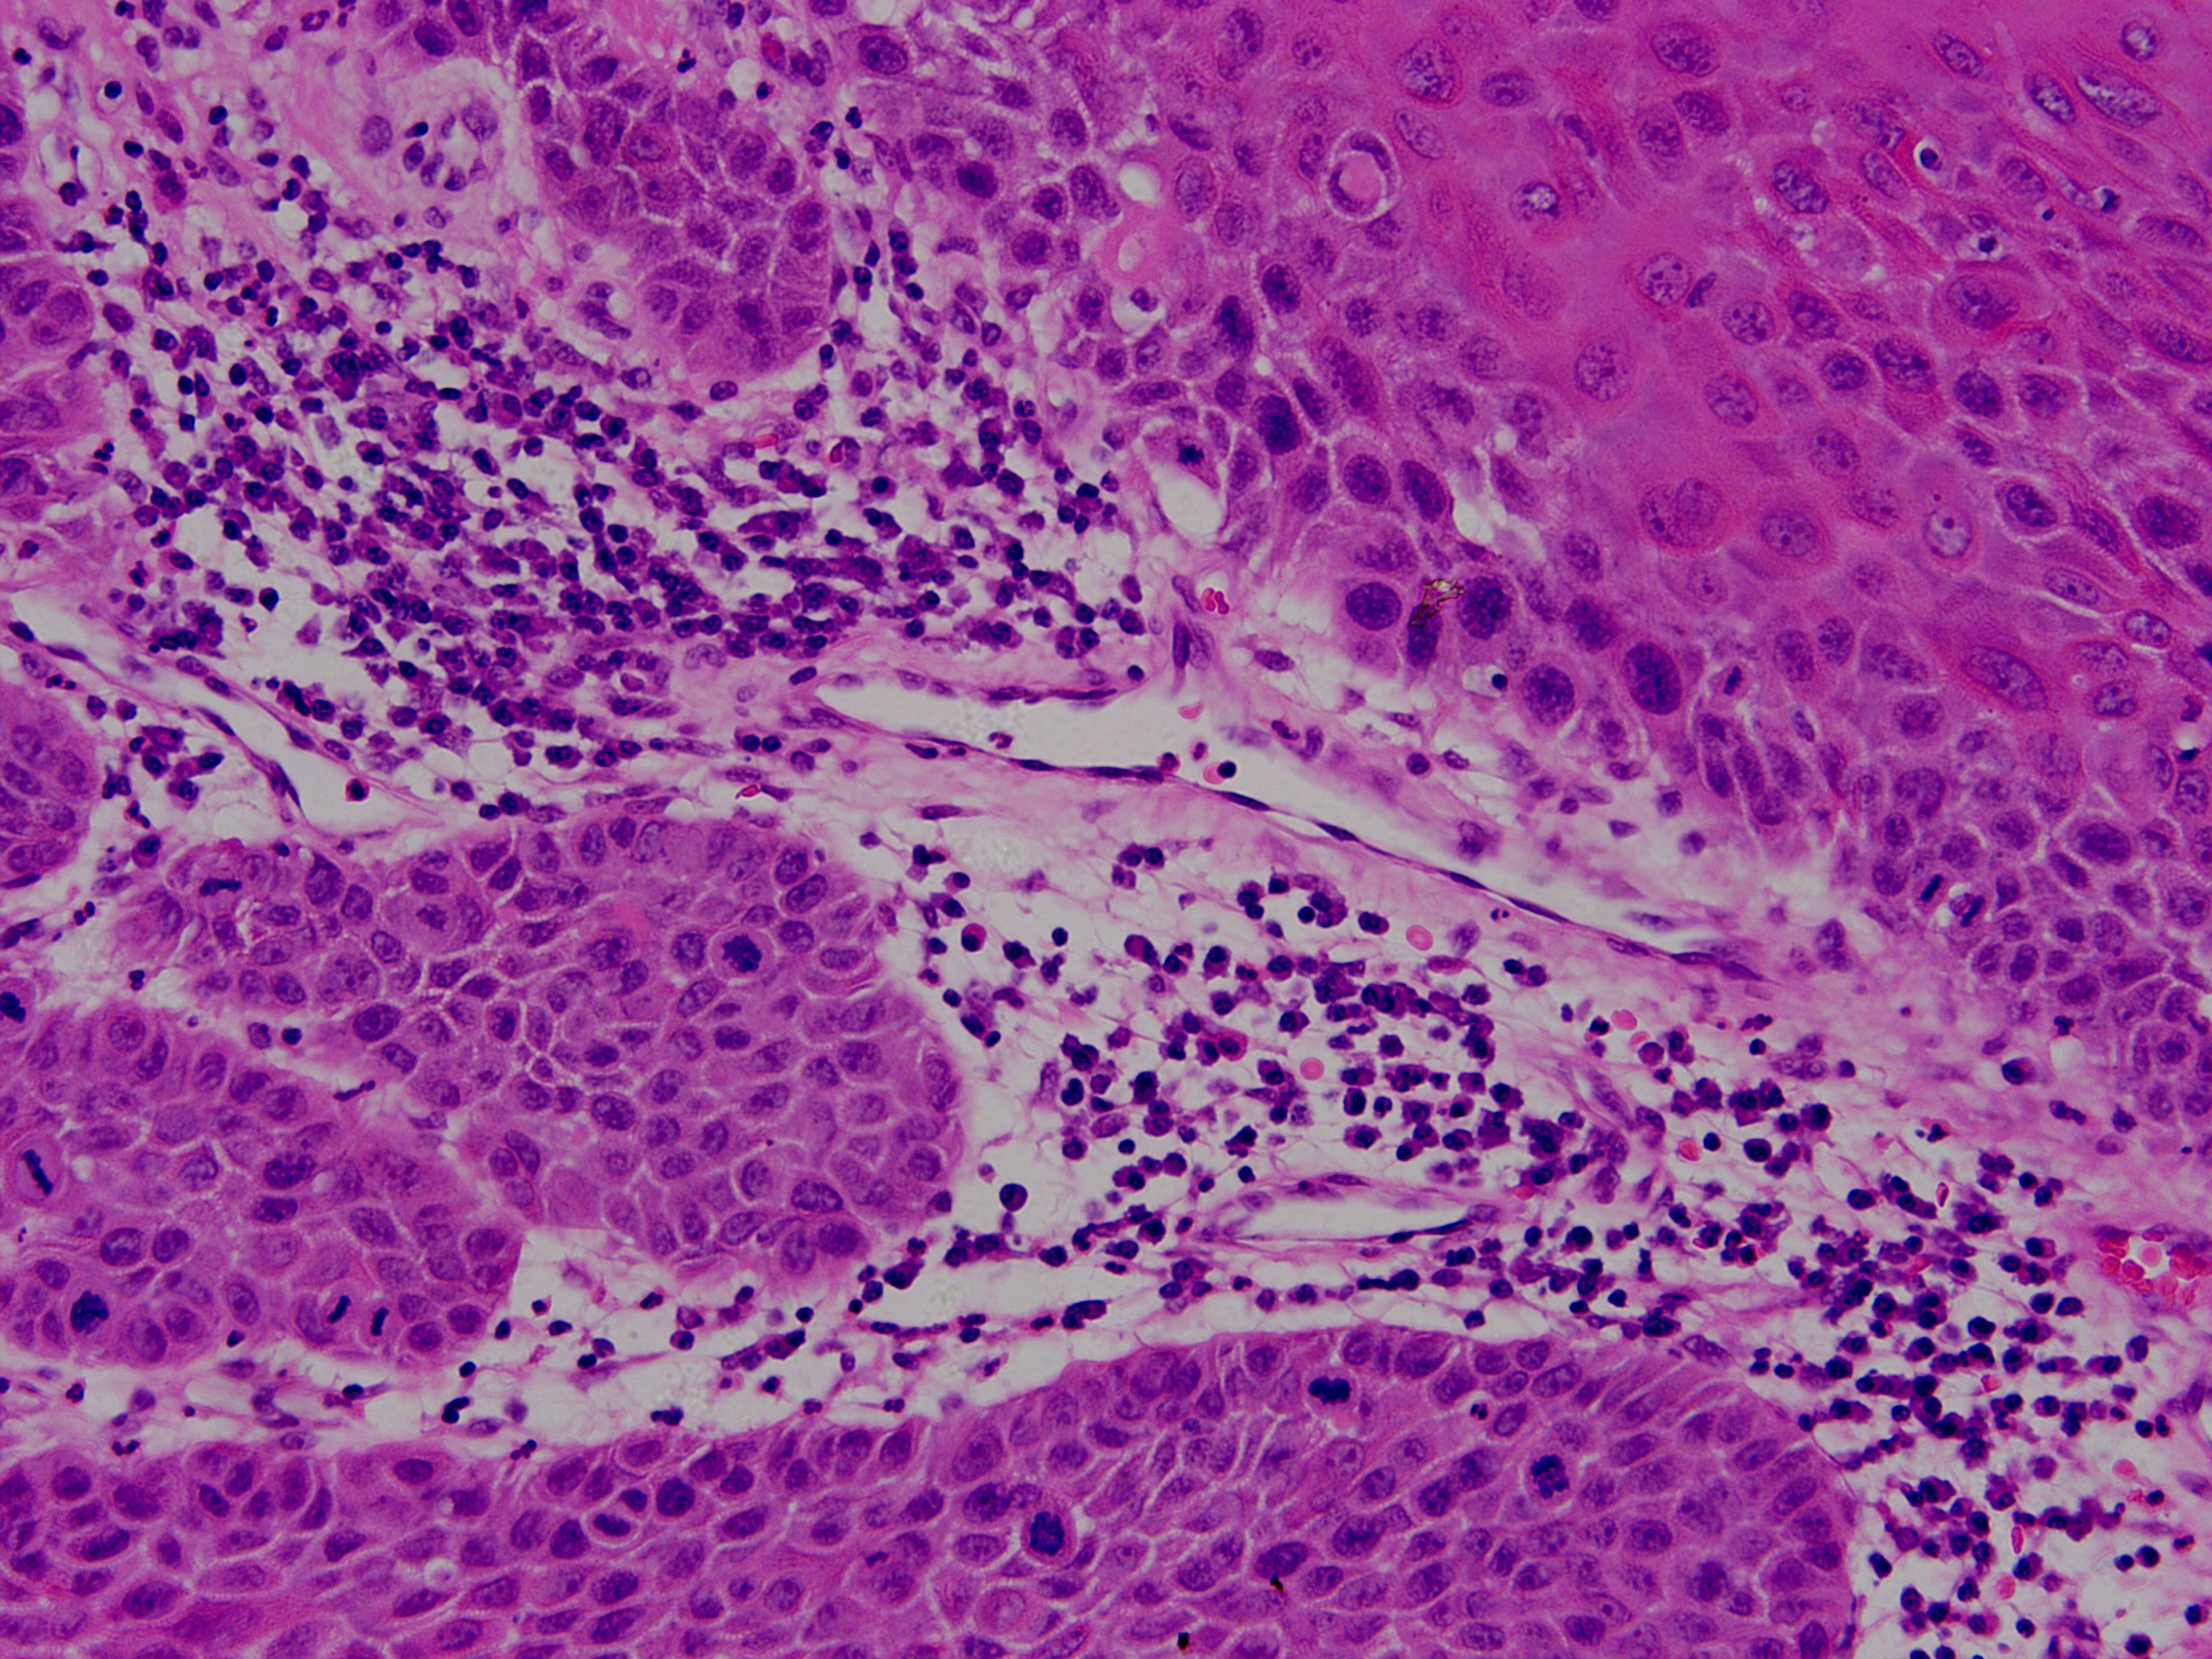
Figure 1. H&E, 20× objective.
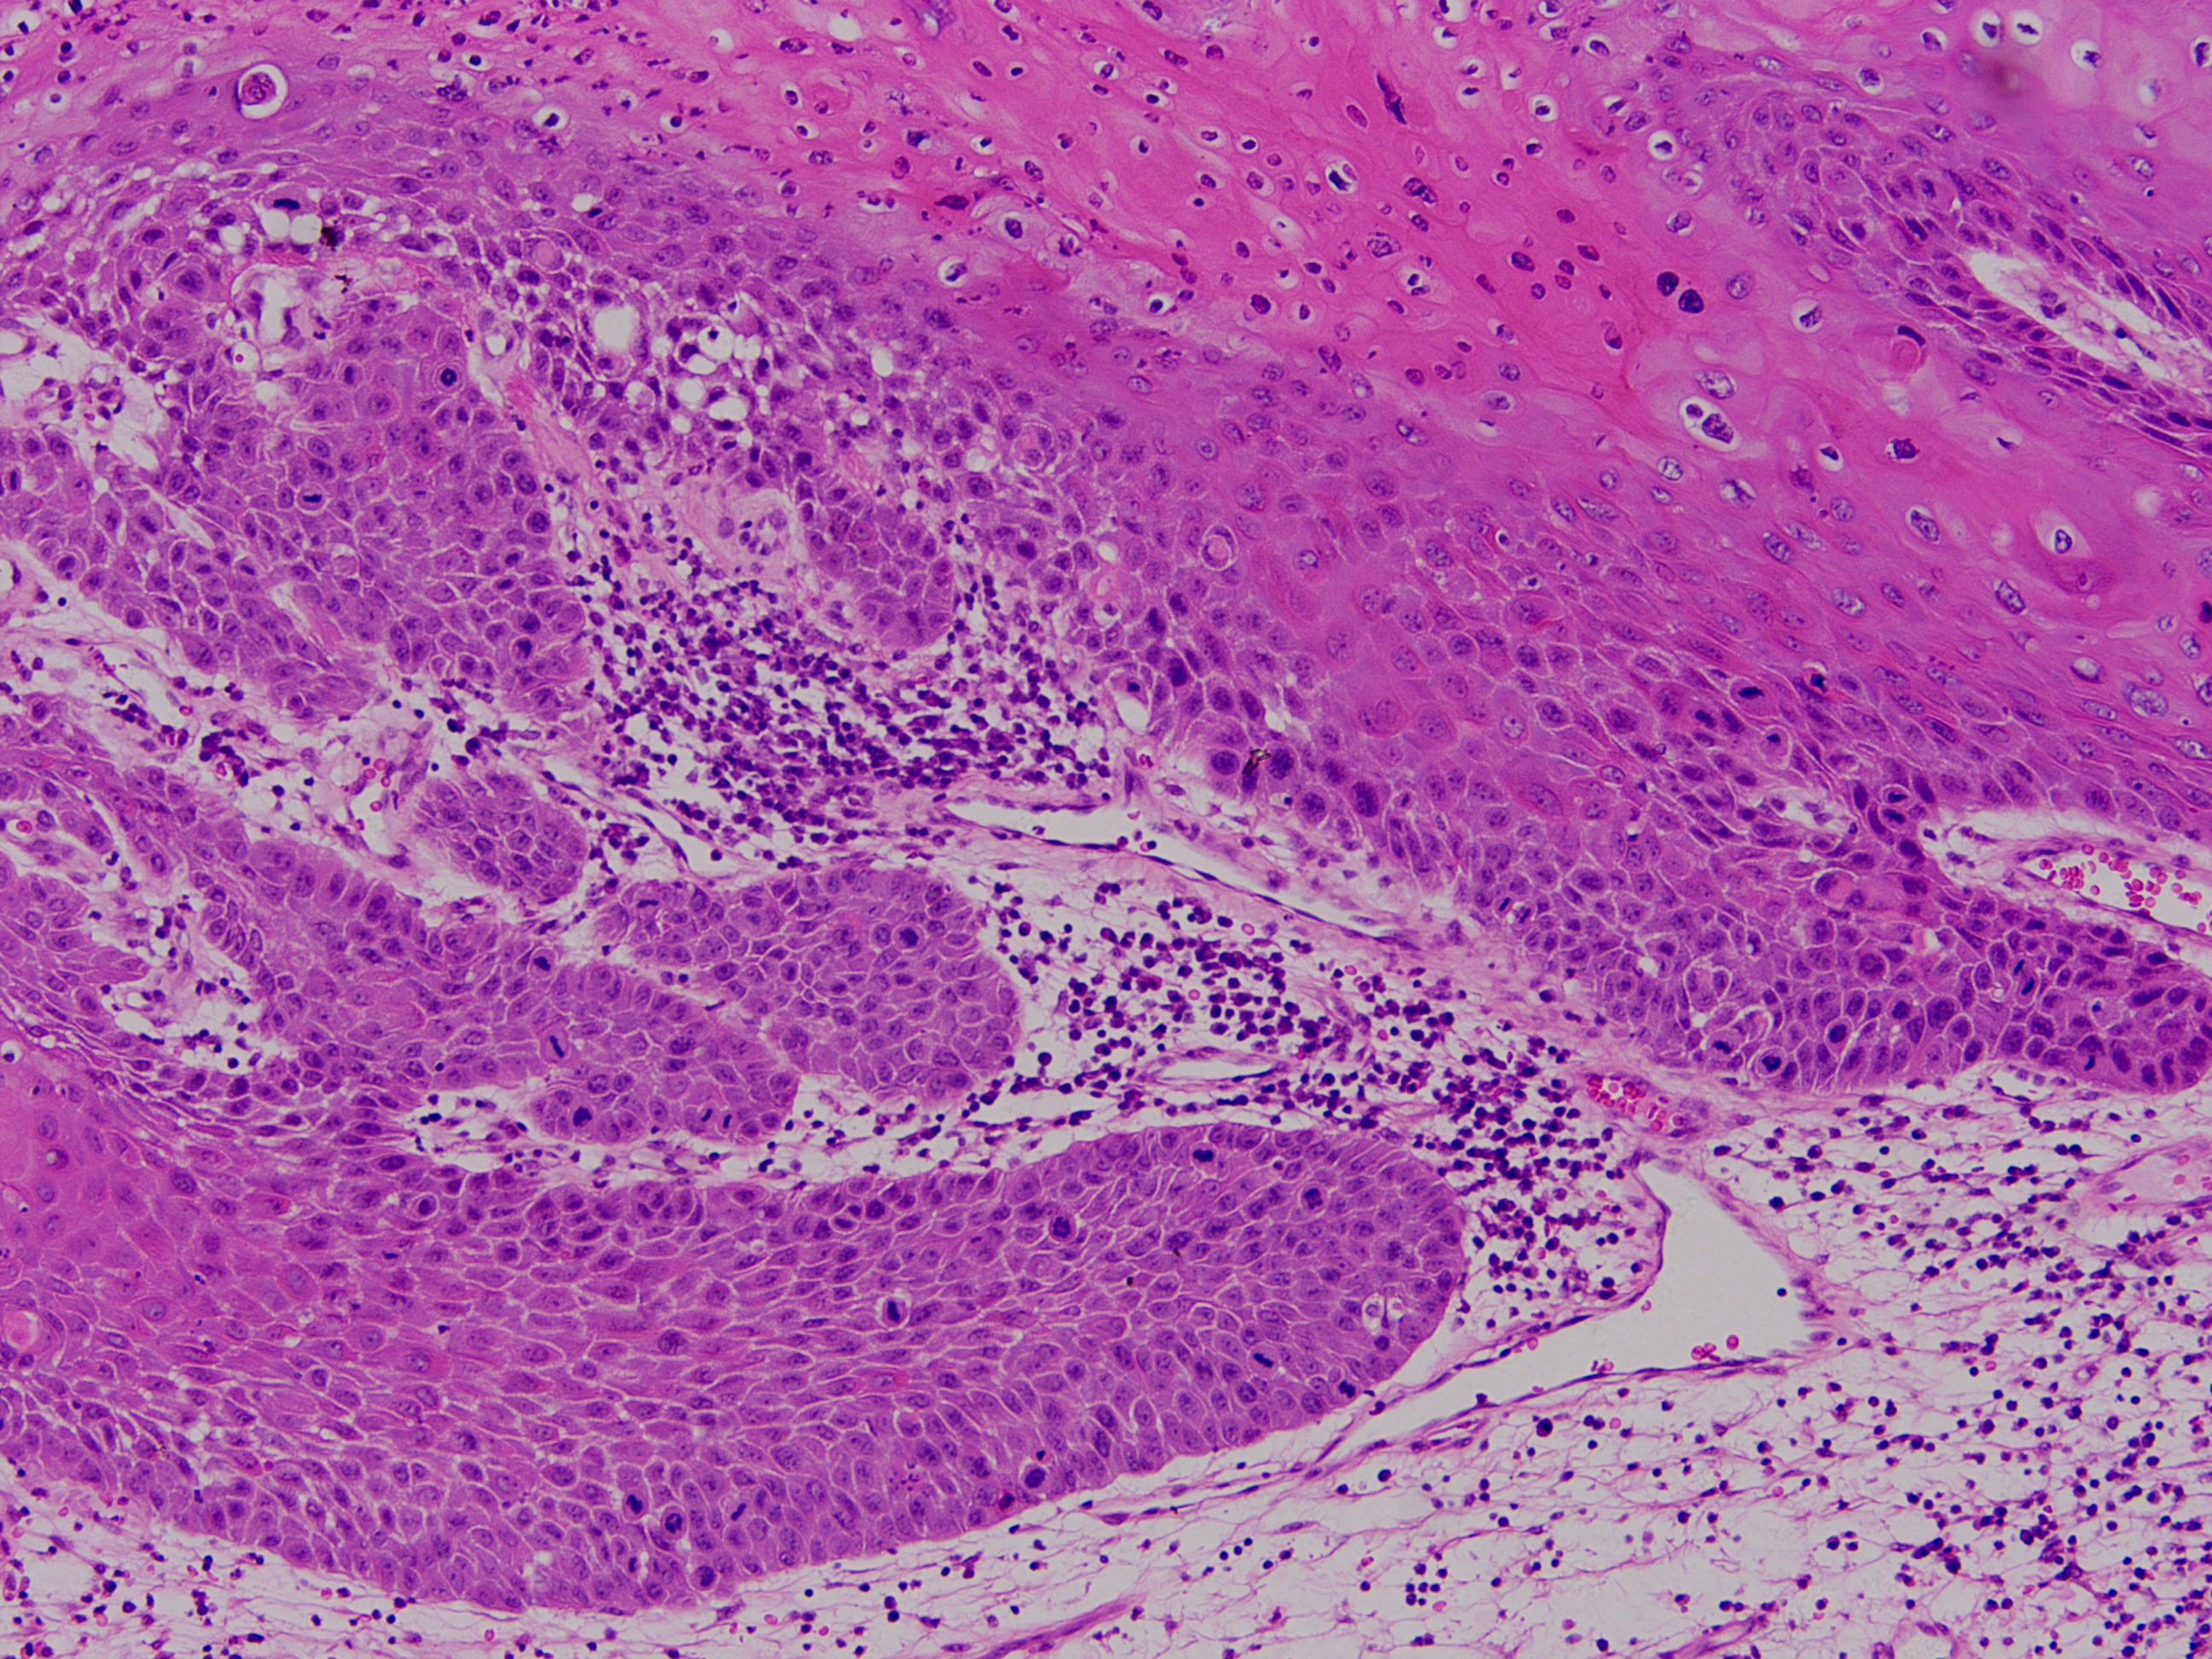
Figure 2. H&E, 10× objective.
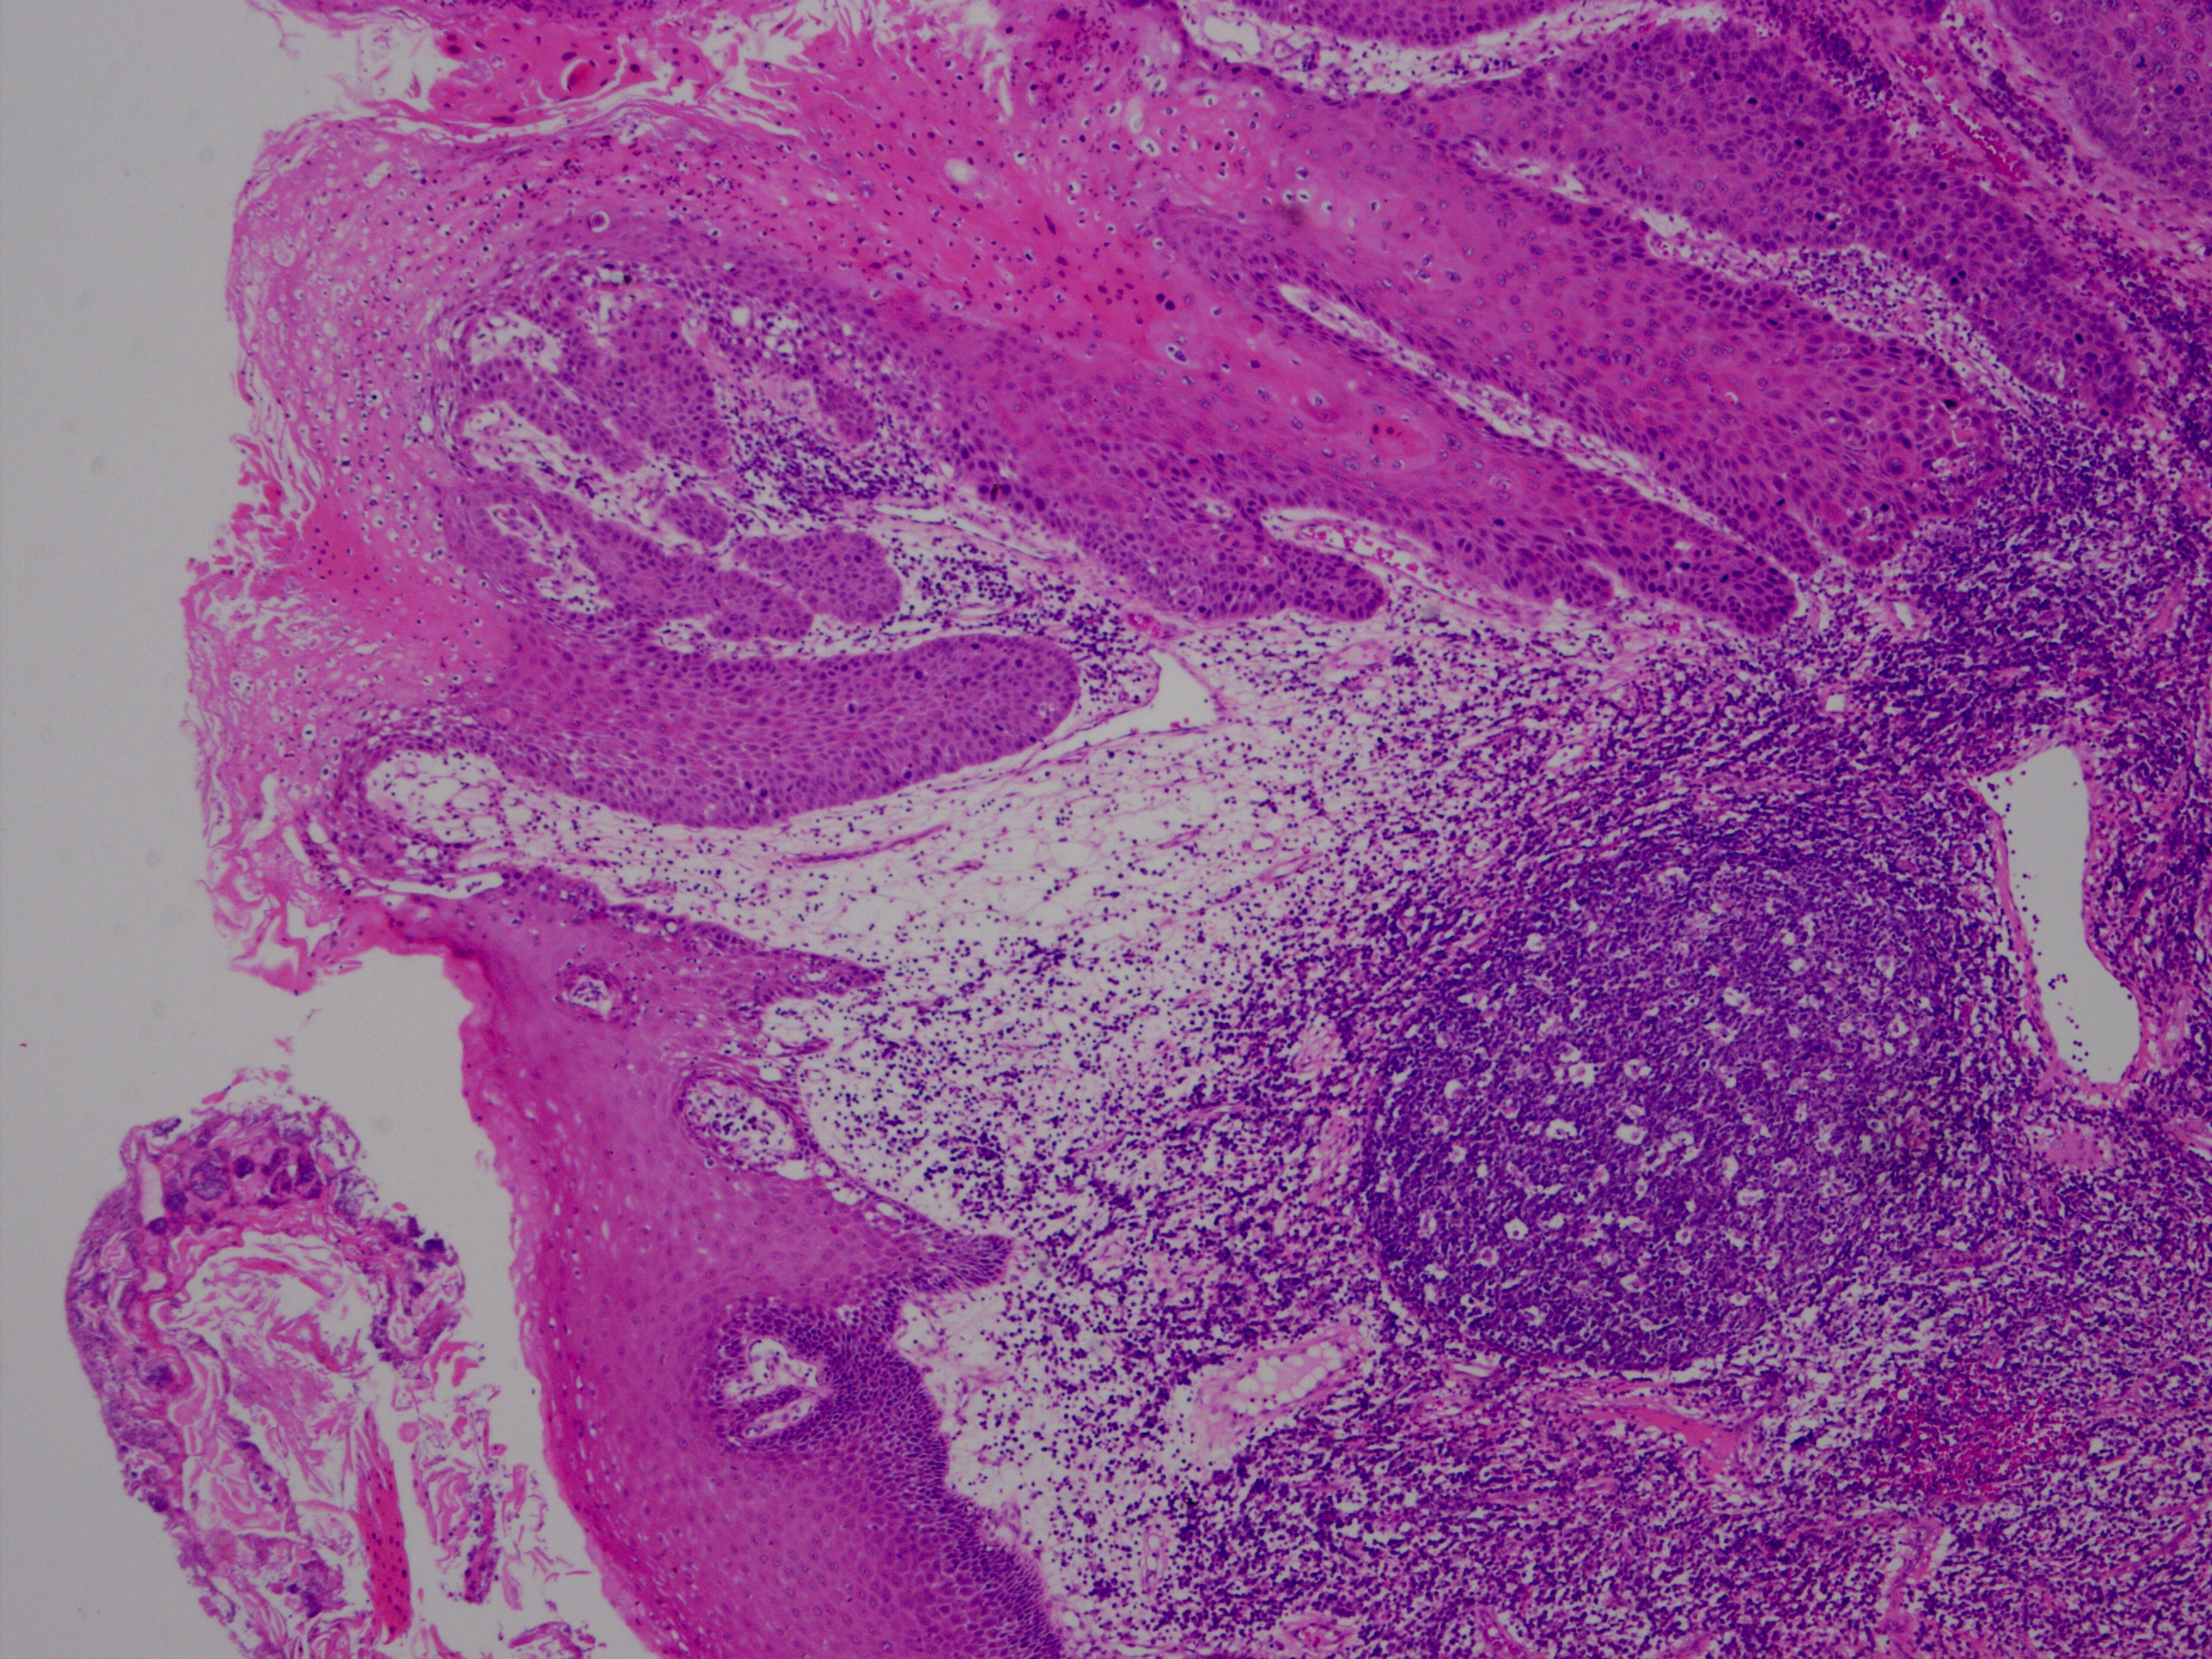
Figure 3. H&E, 4× objective.
Paraffin section from the tongue, H&E: three views of one area from the lesion.
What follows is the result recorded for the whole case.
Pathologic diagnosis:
Moderately differentiated oral squamous cell carcinoma.